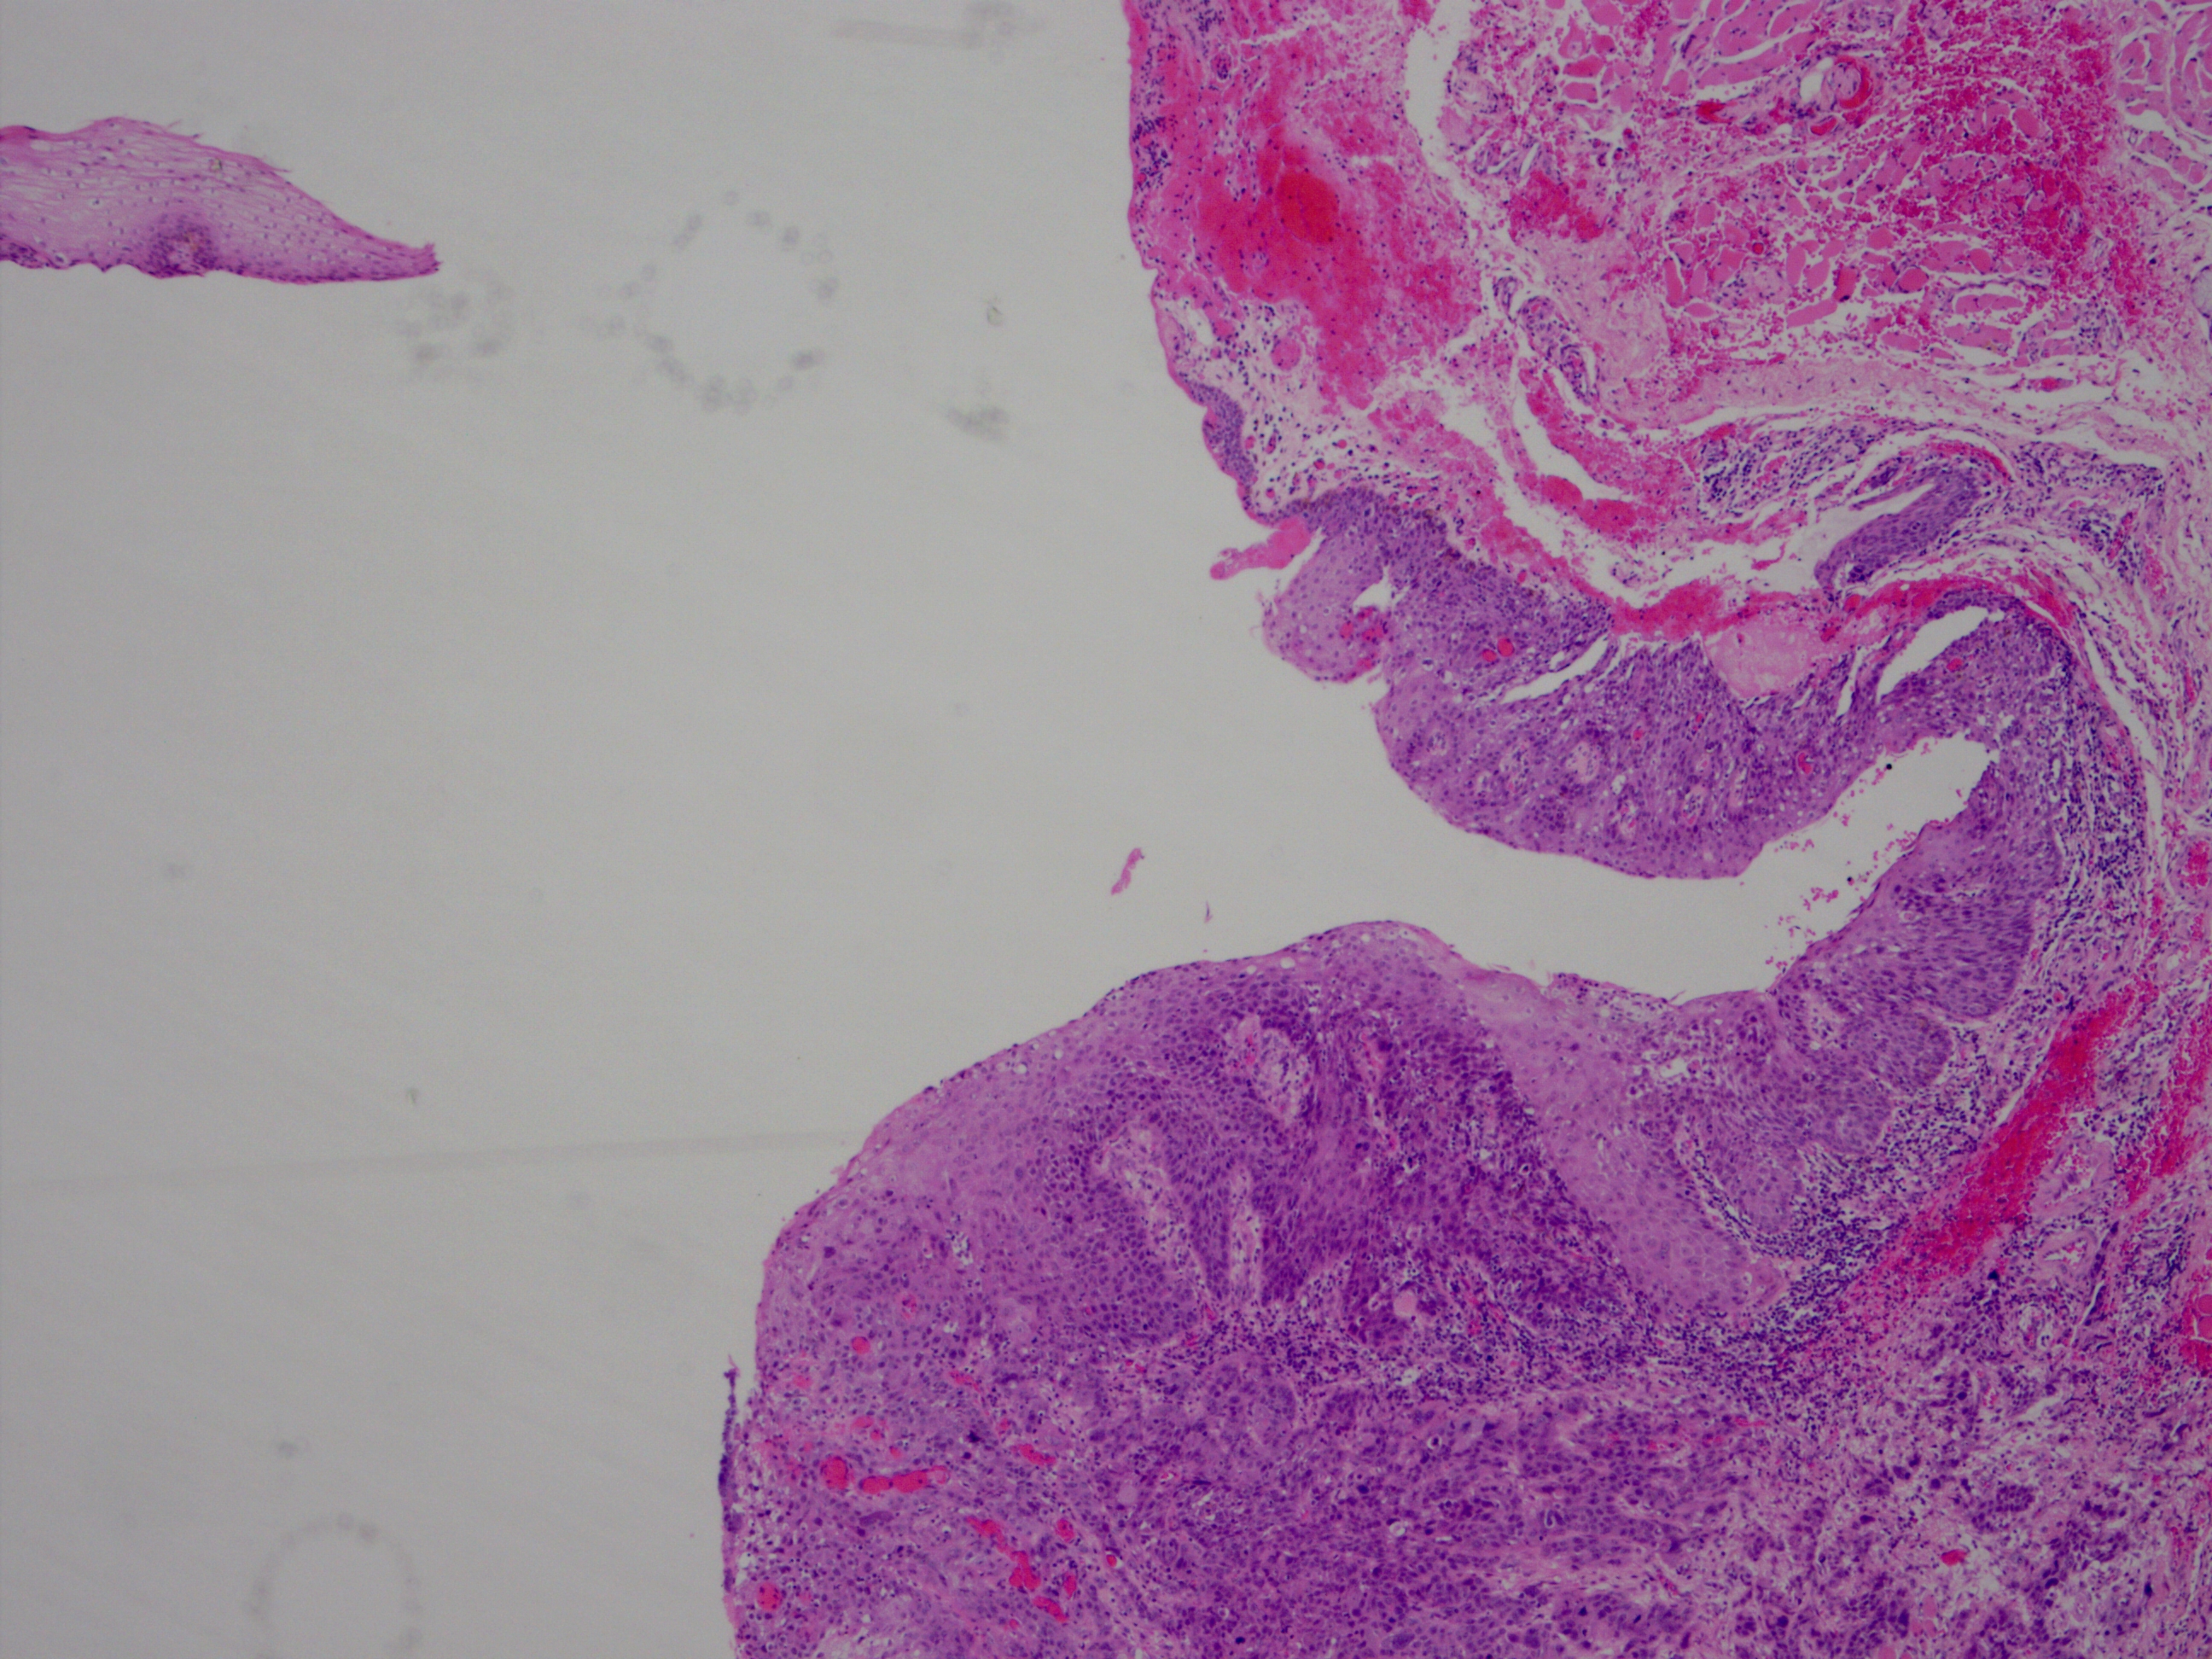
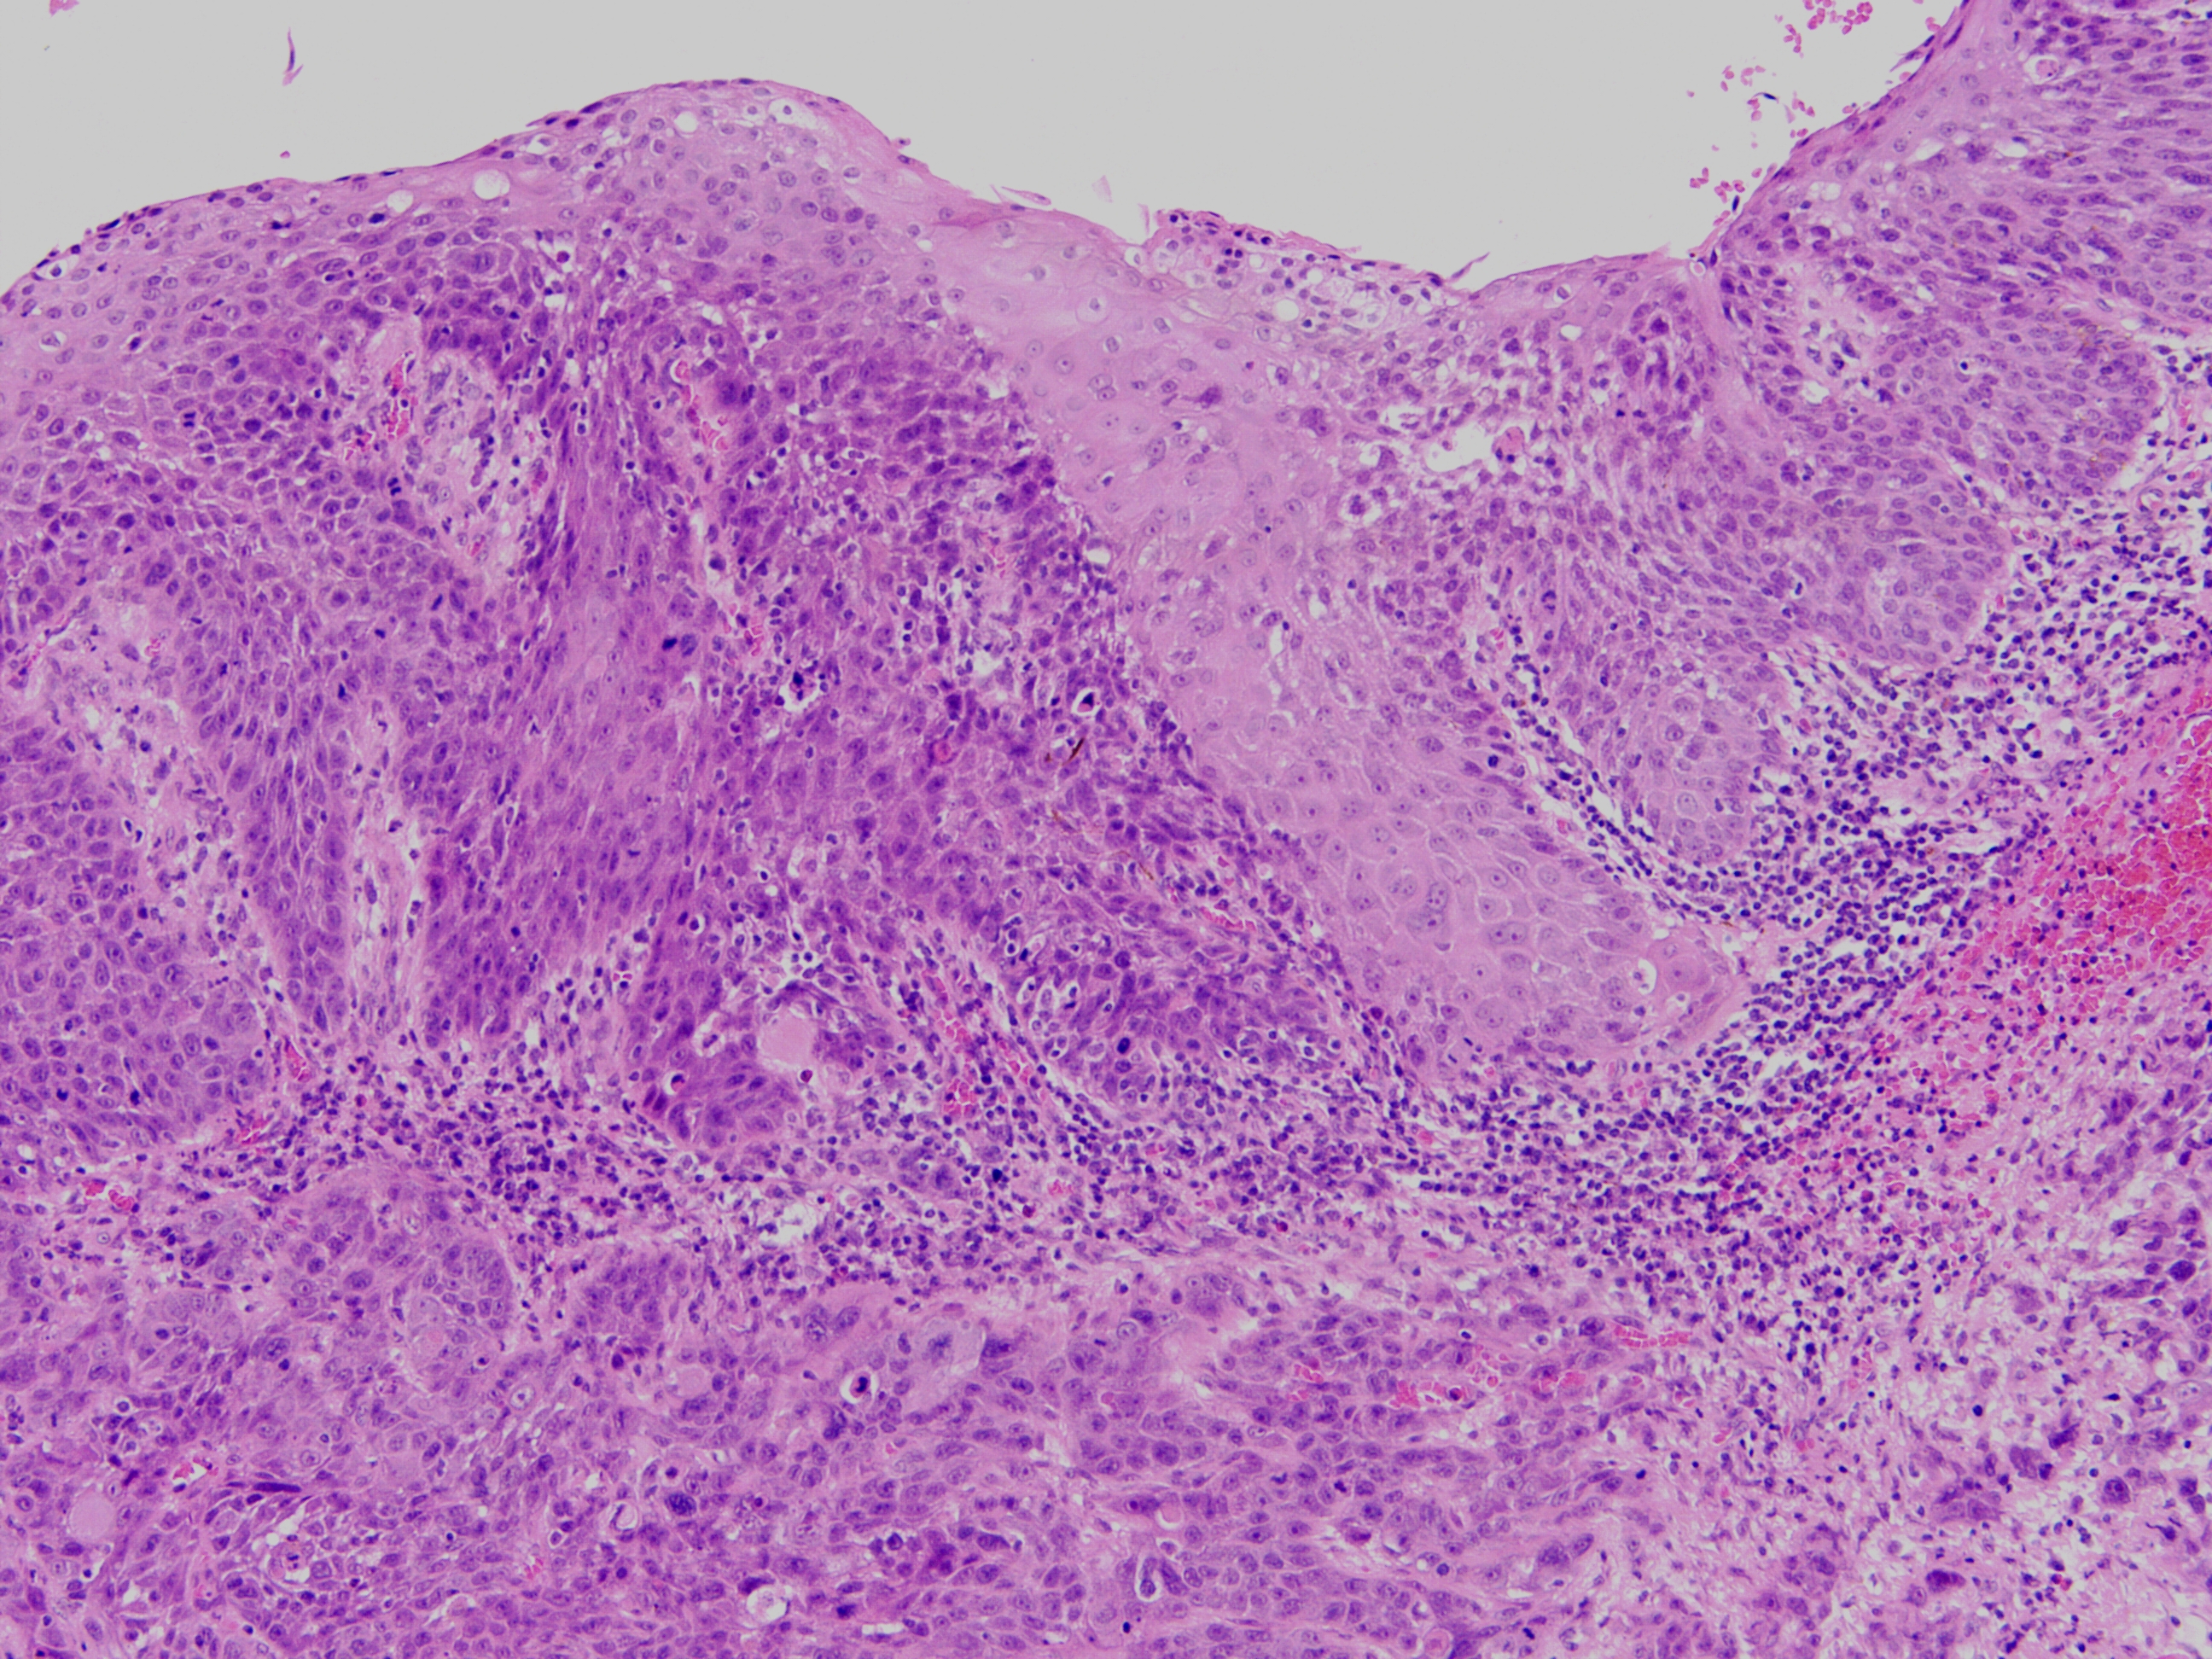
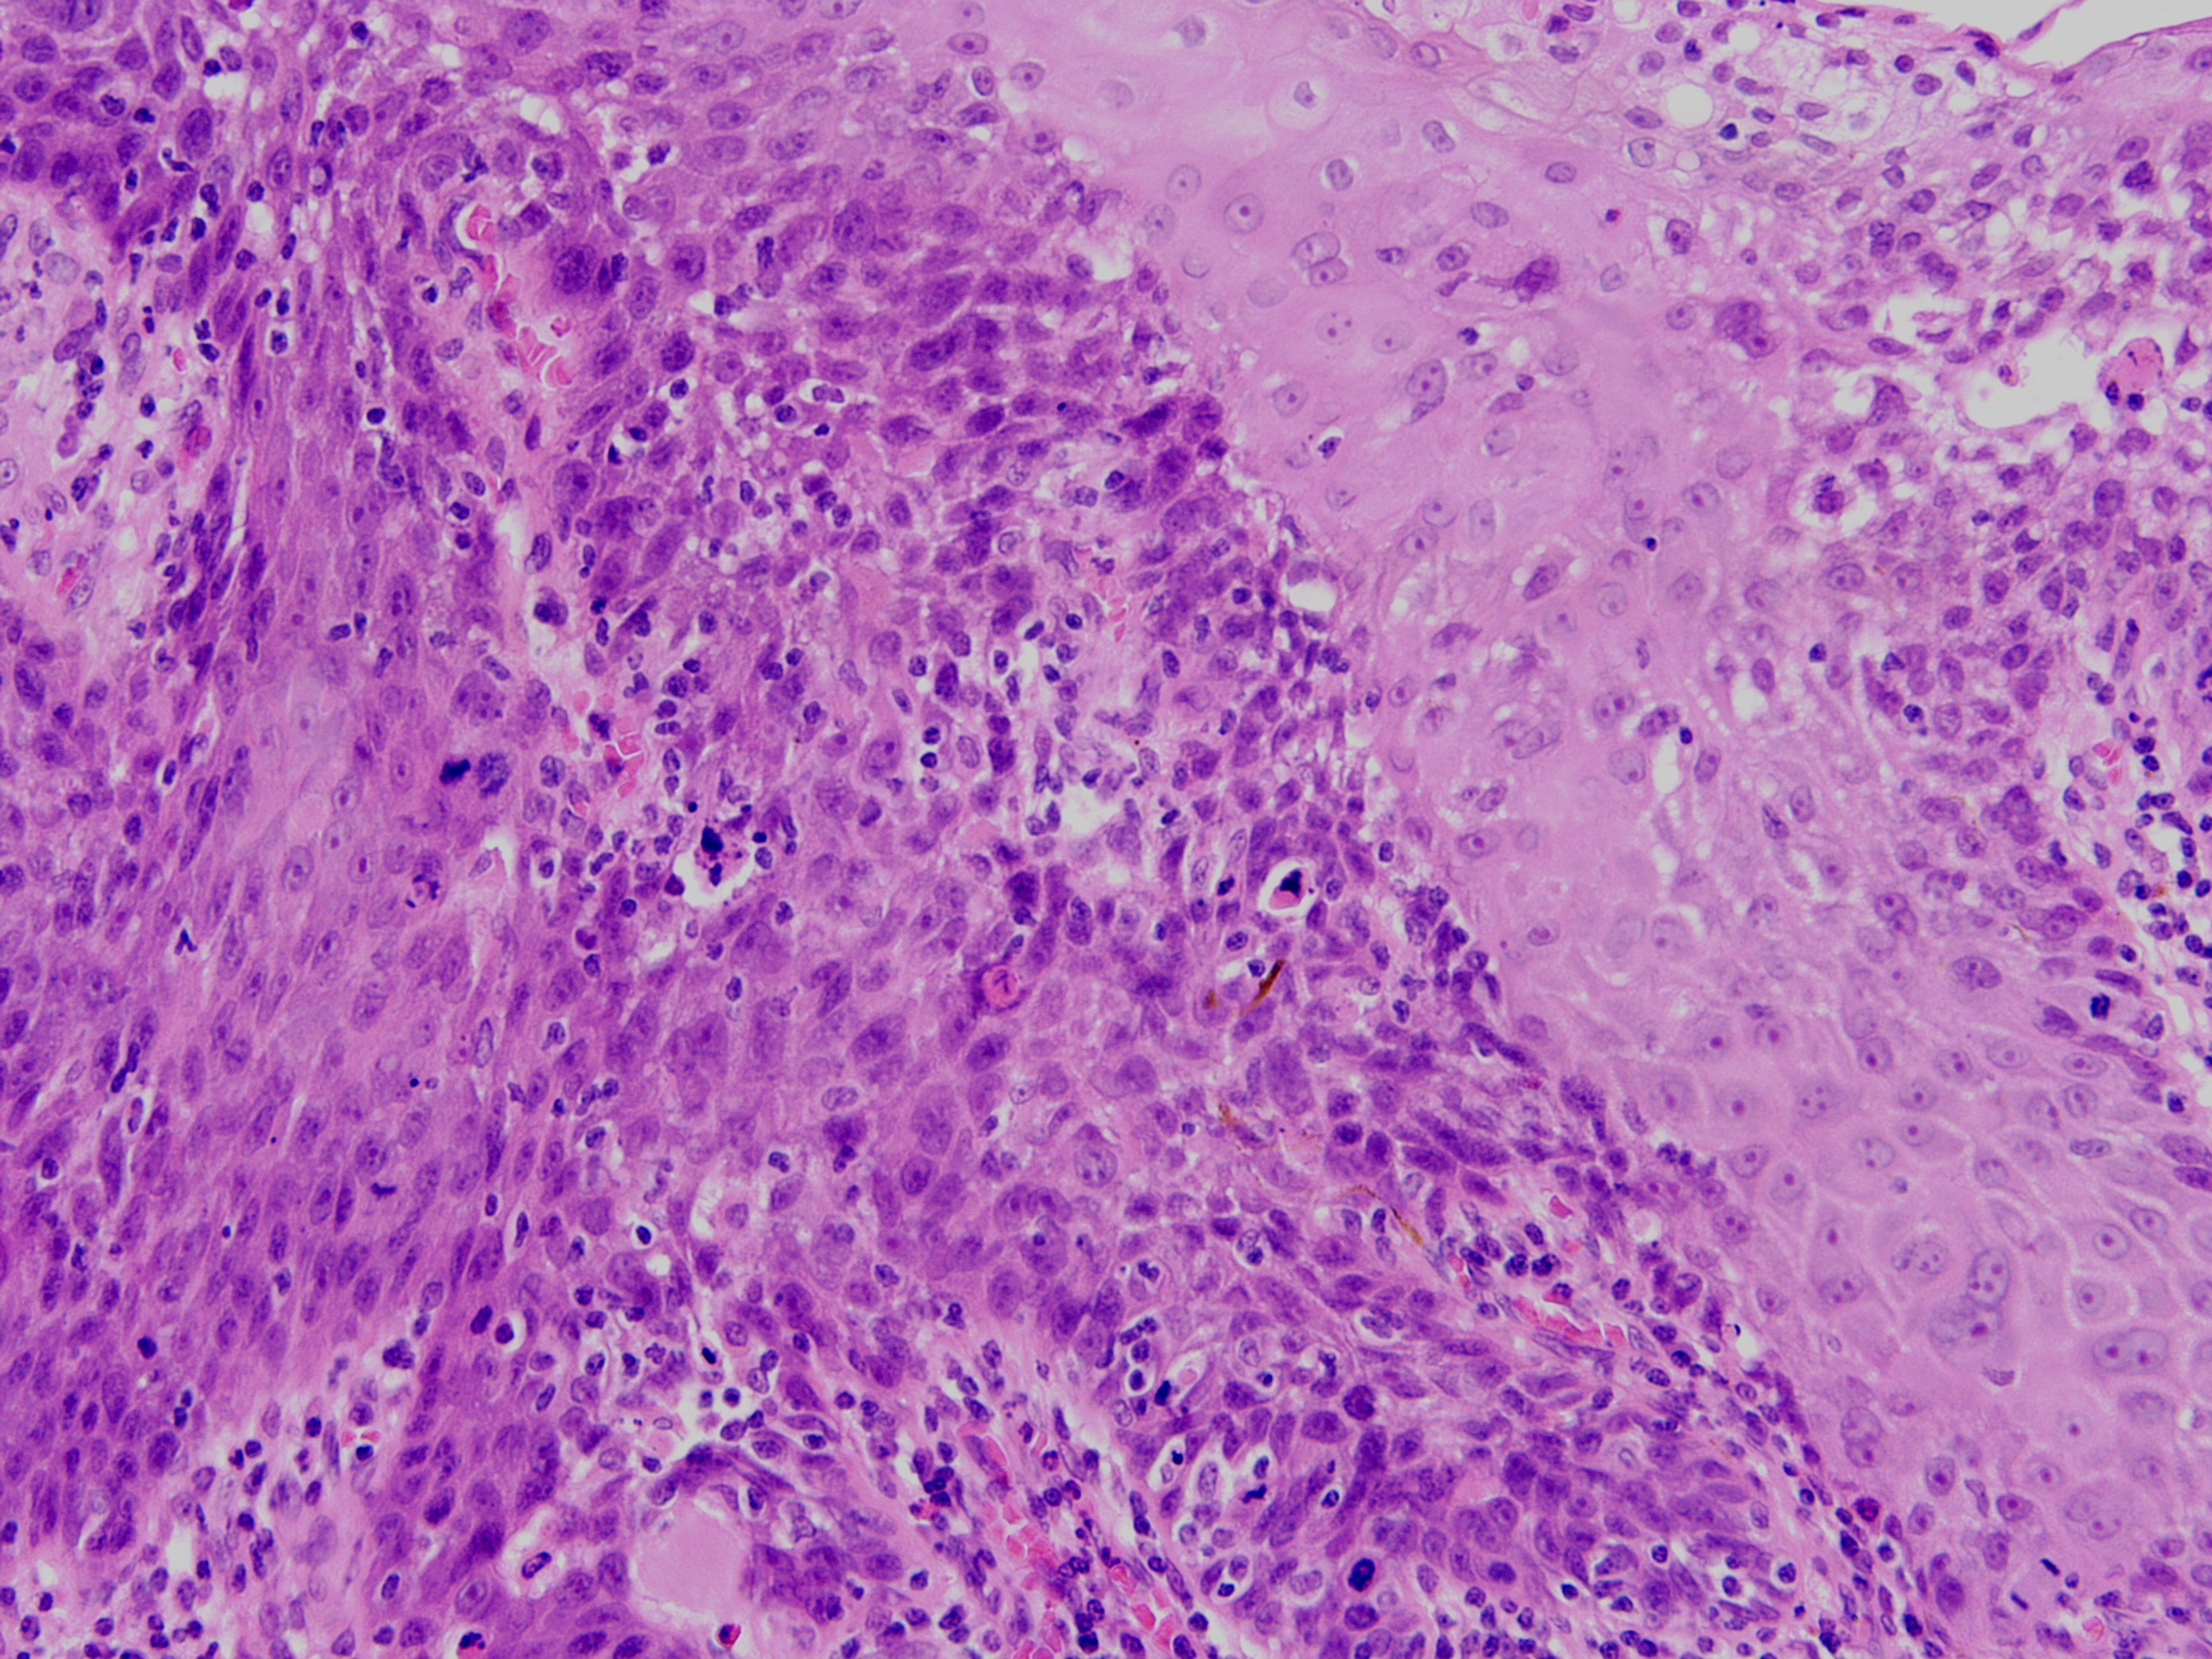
Hematoxylin and eosin section from the gingiva or jaw, with the tumor photographed through the microscope at ×40, ×100 and ×200, in that order.
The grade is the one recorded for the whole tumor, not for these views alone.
The diagnosis is squamous cell carcinoma (SCC), moderately differentiated.